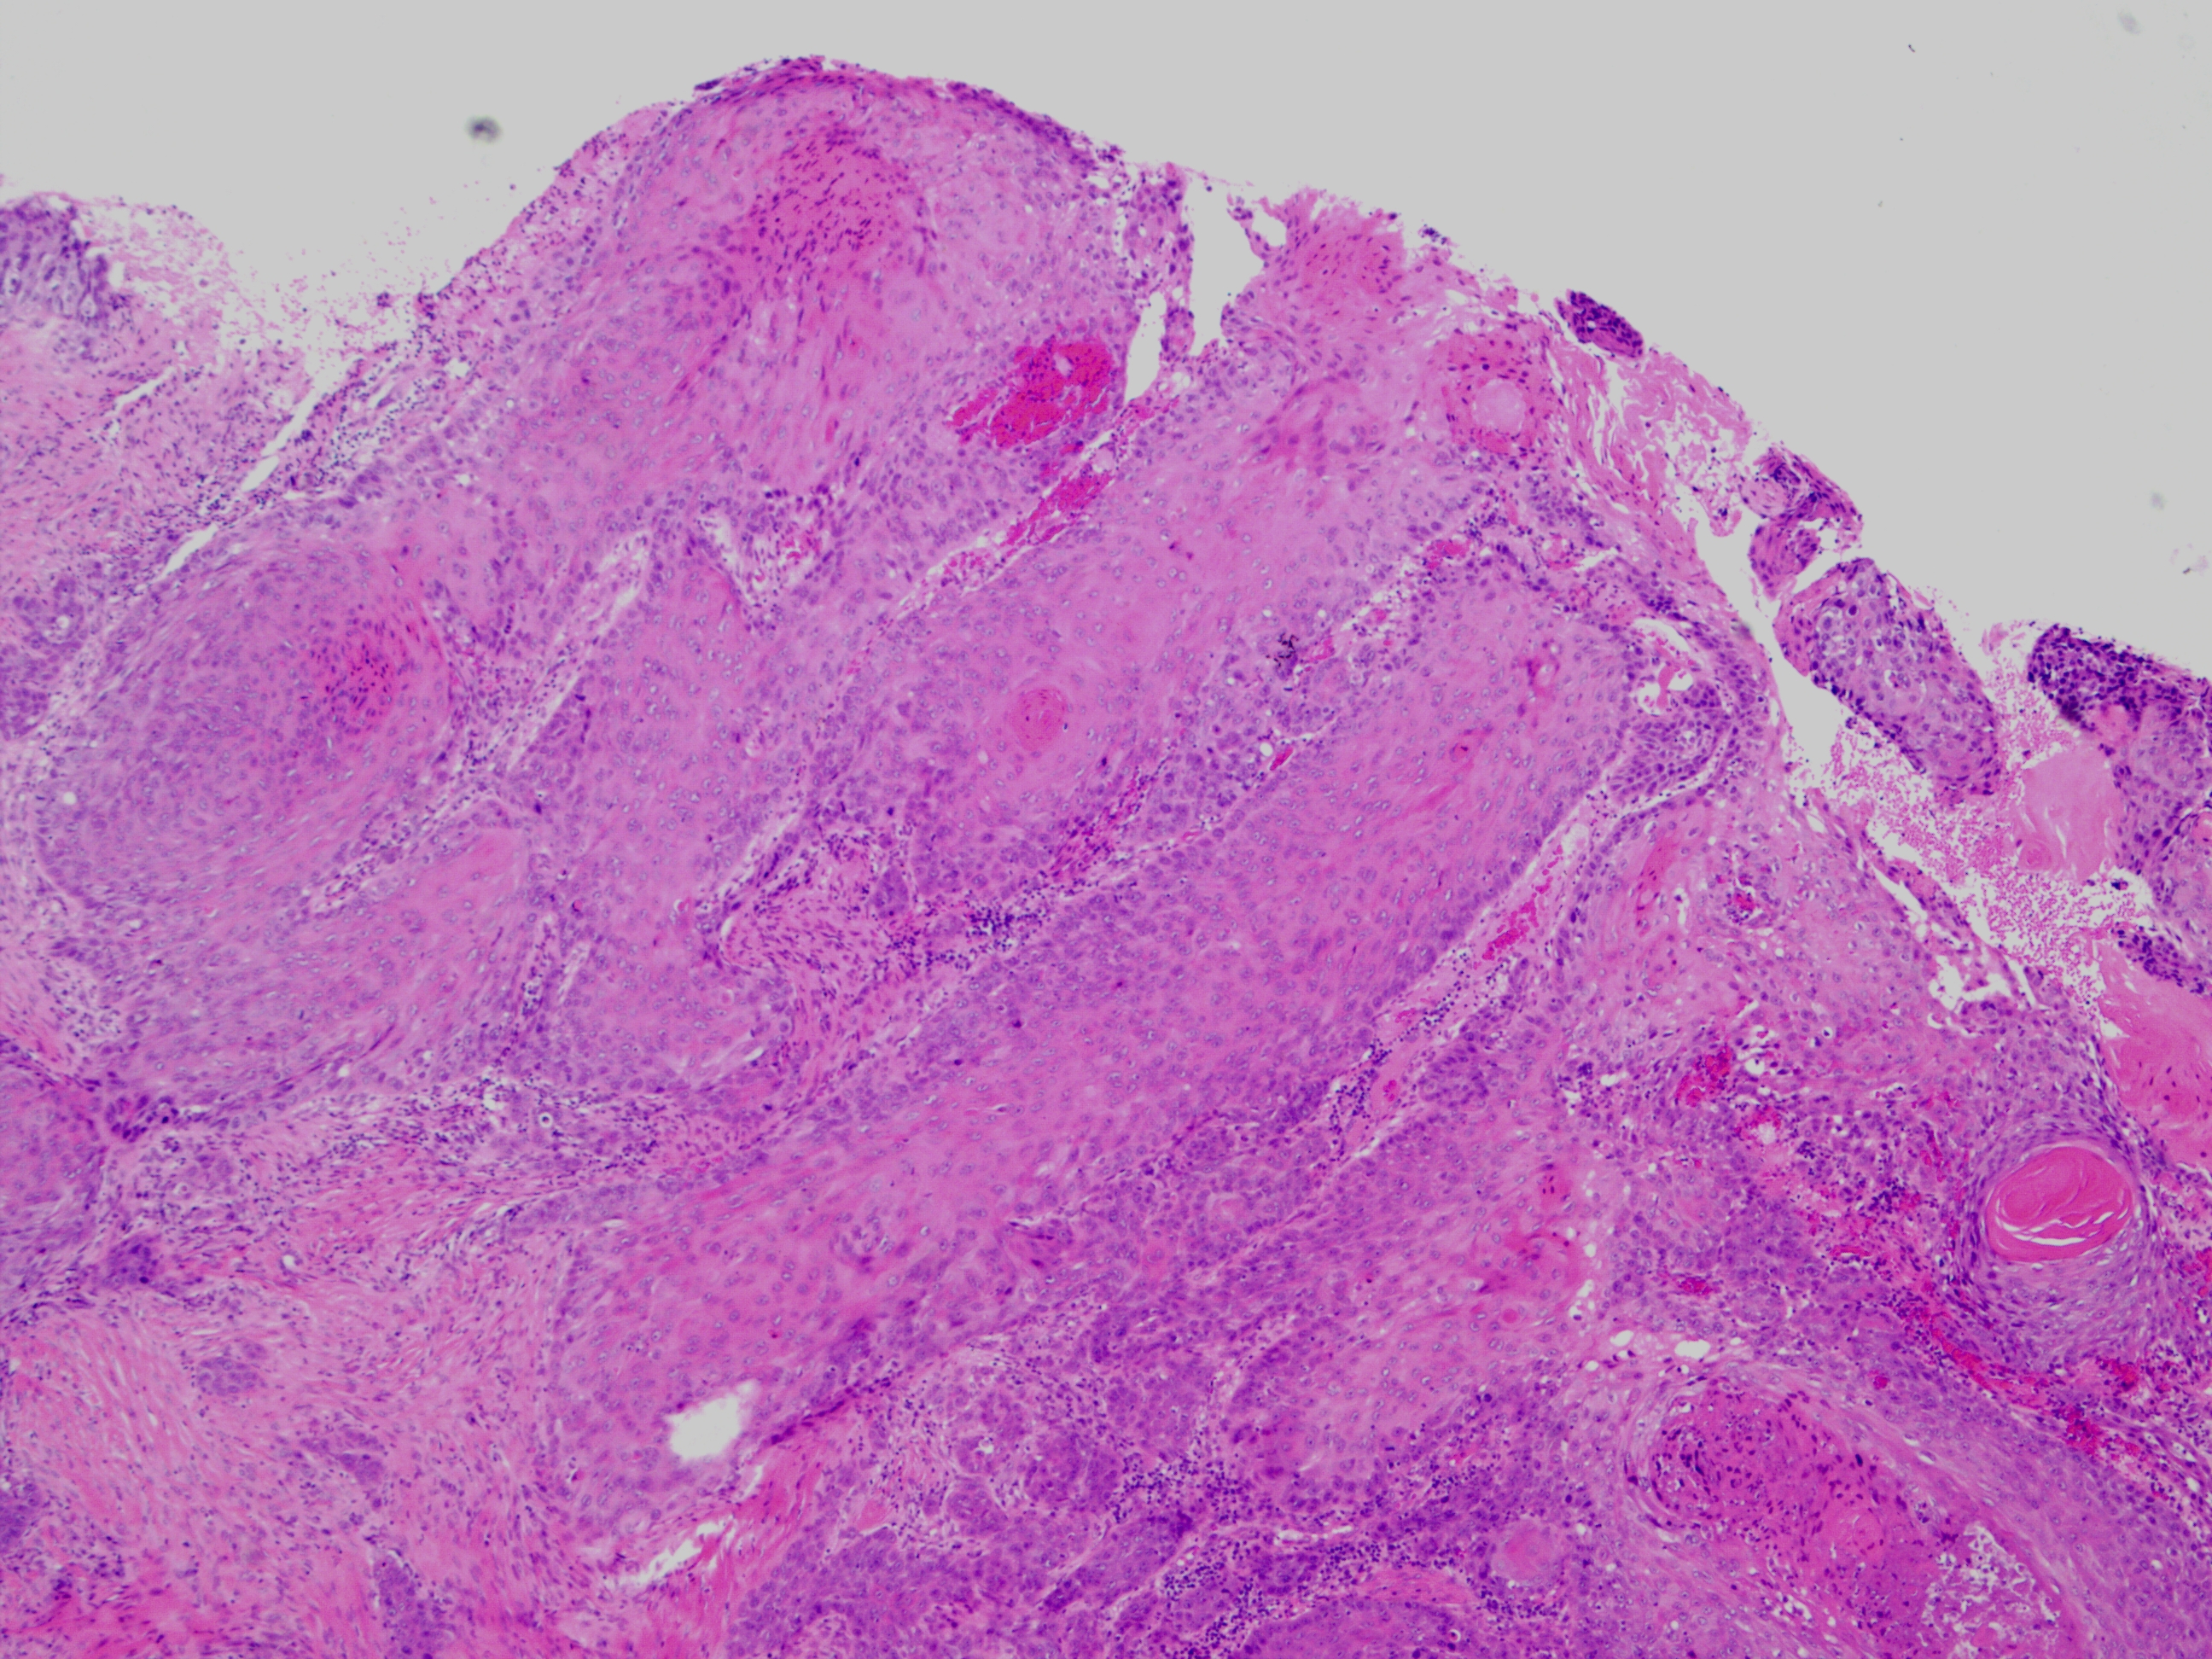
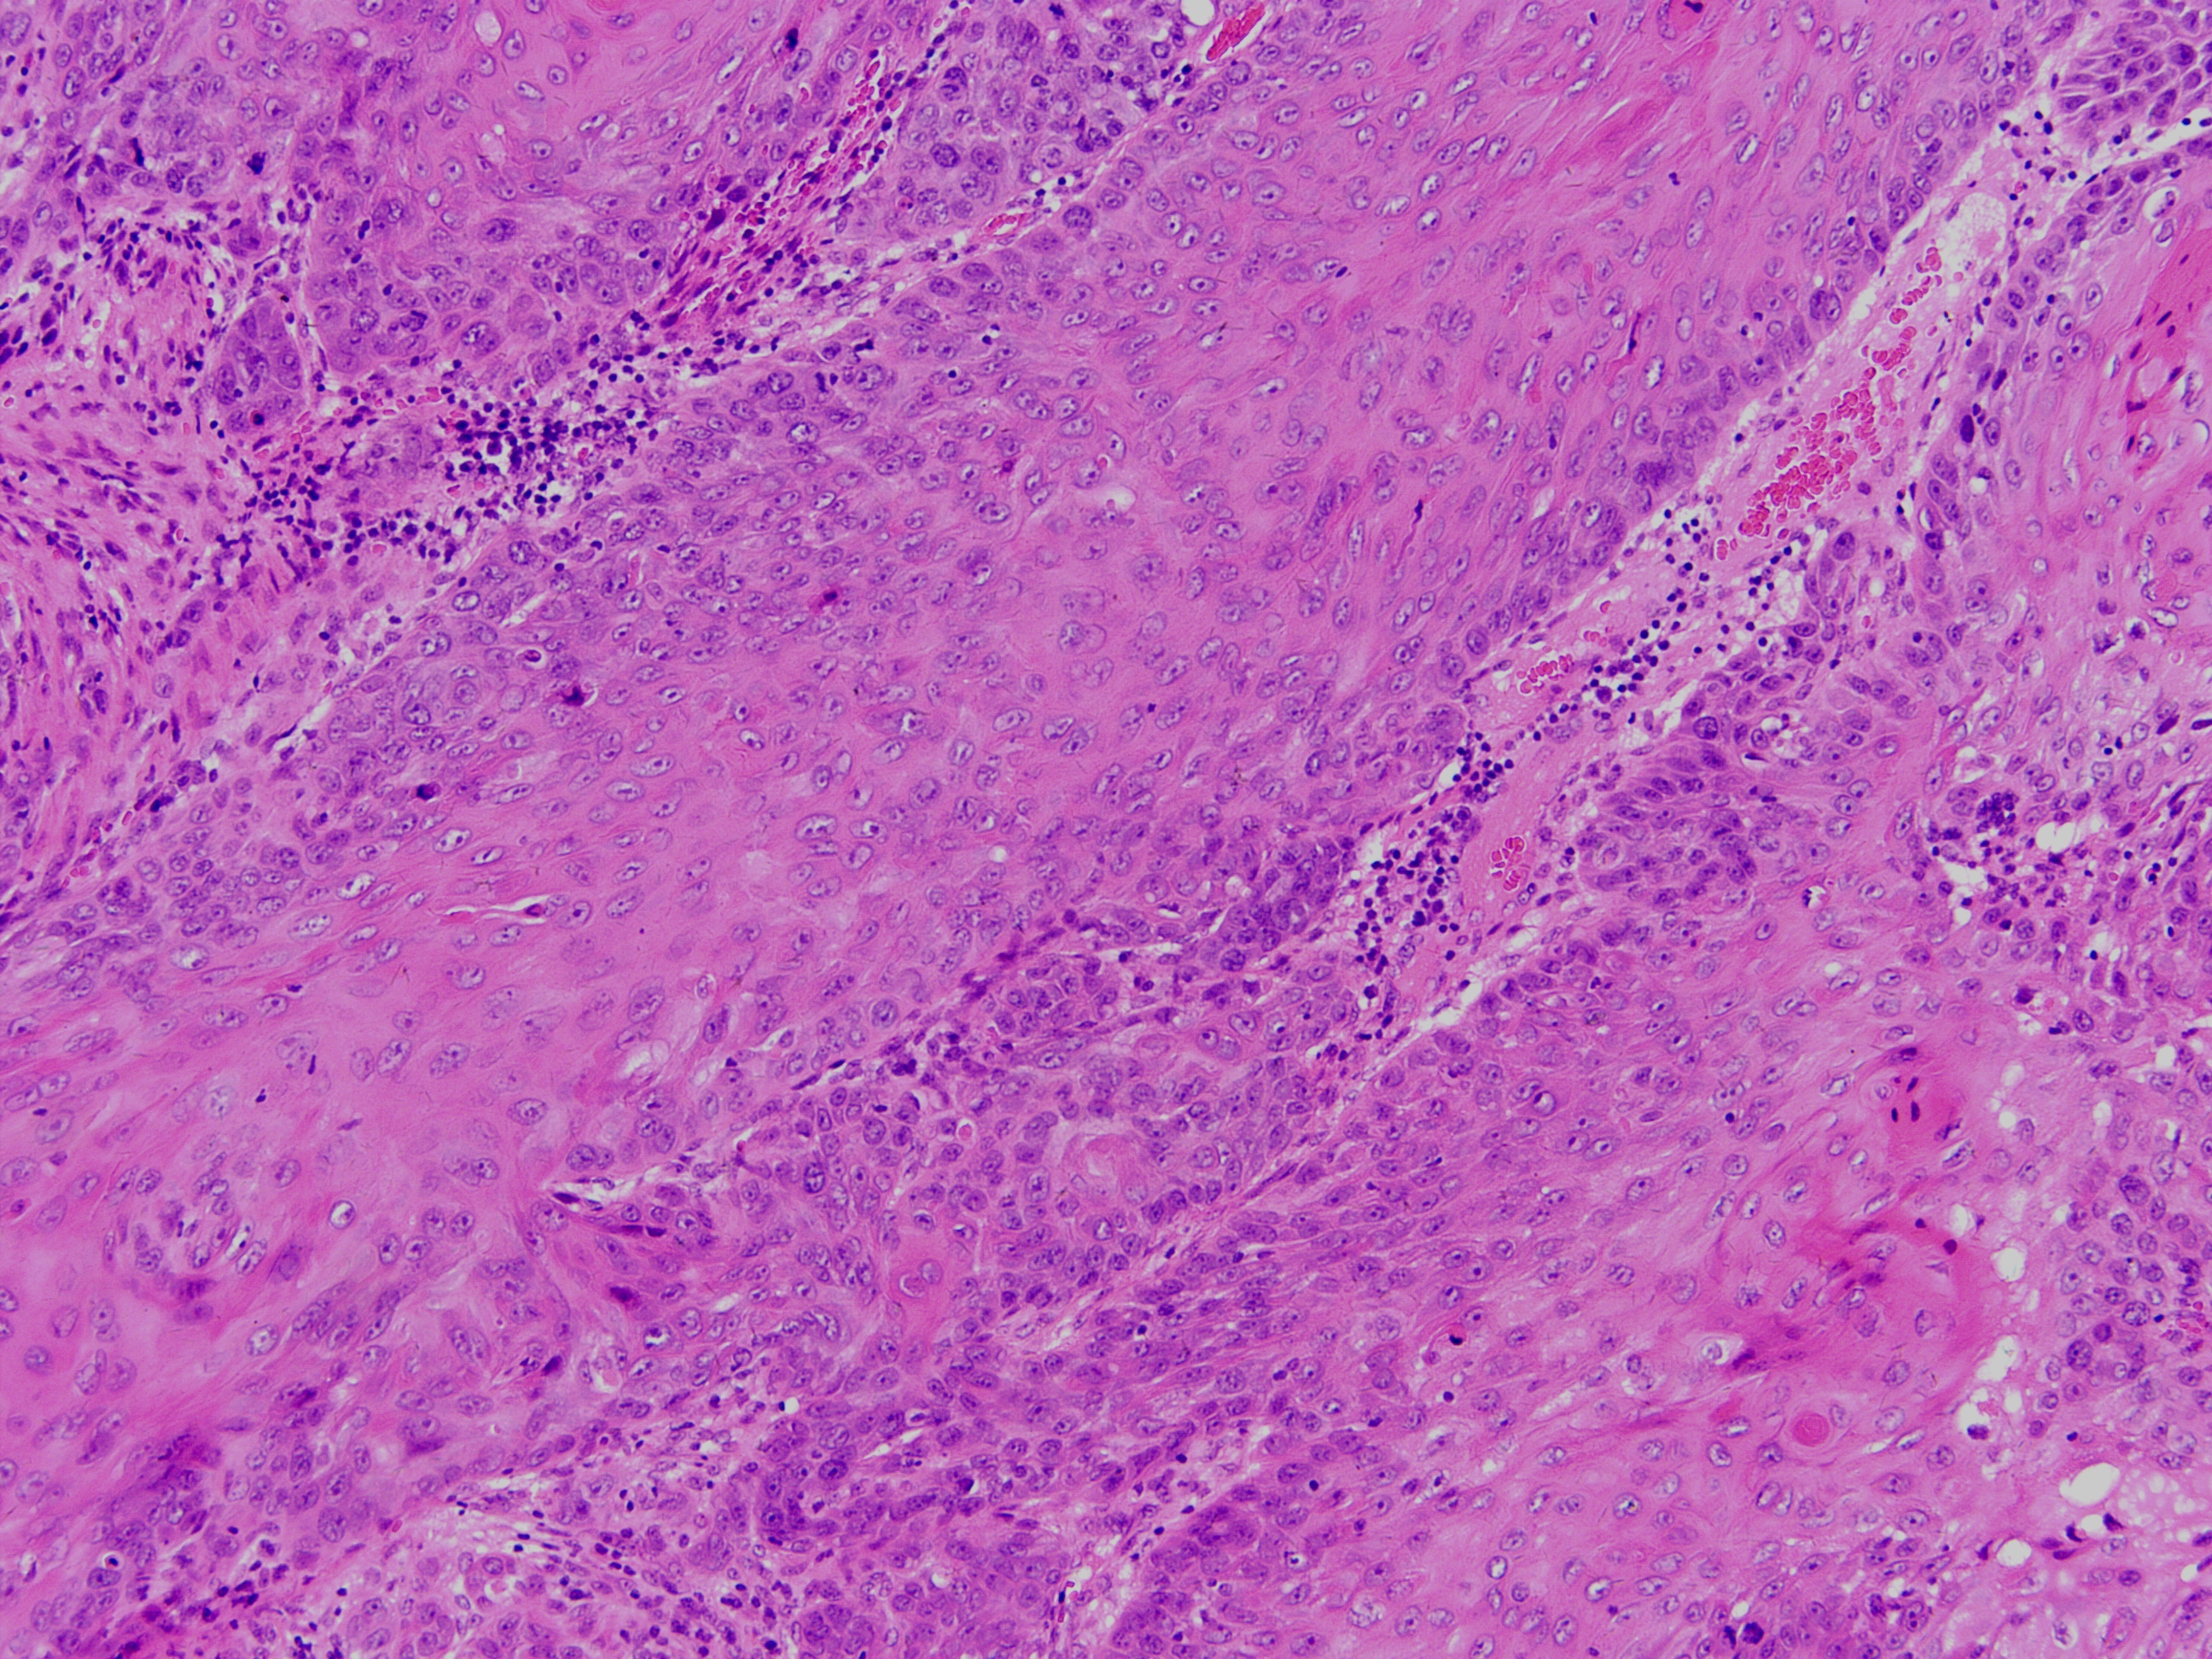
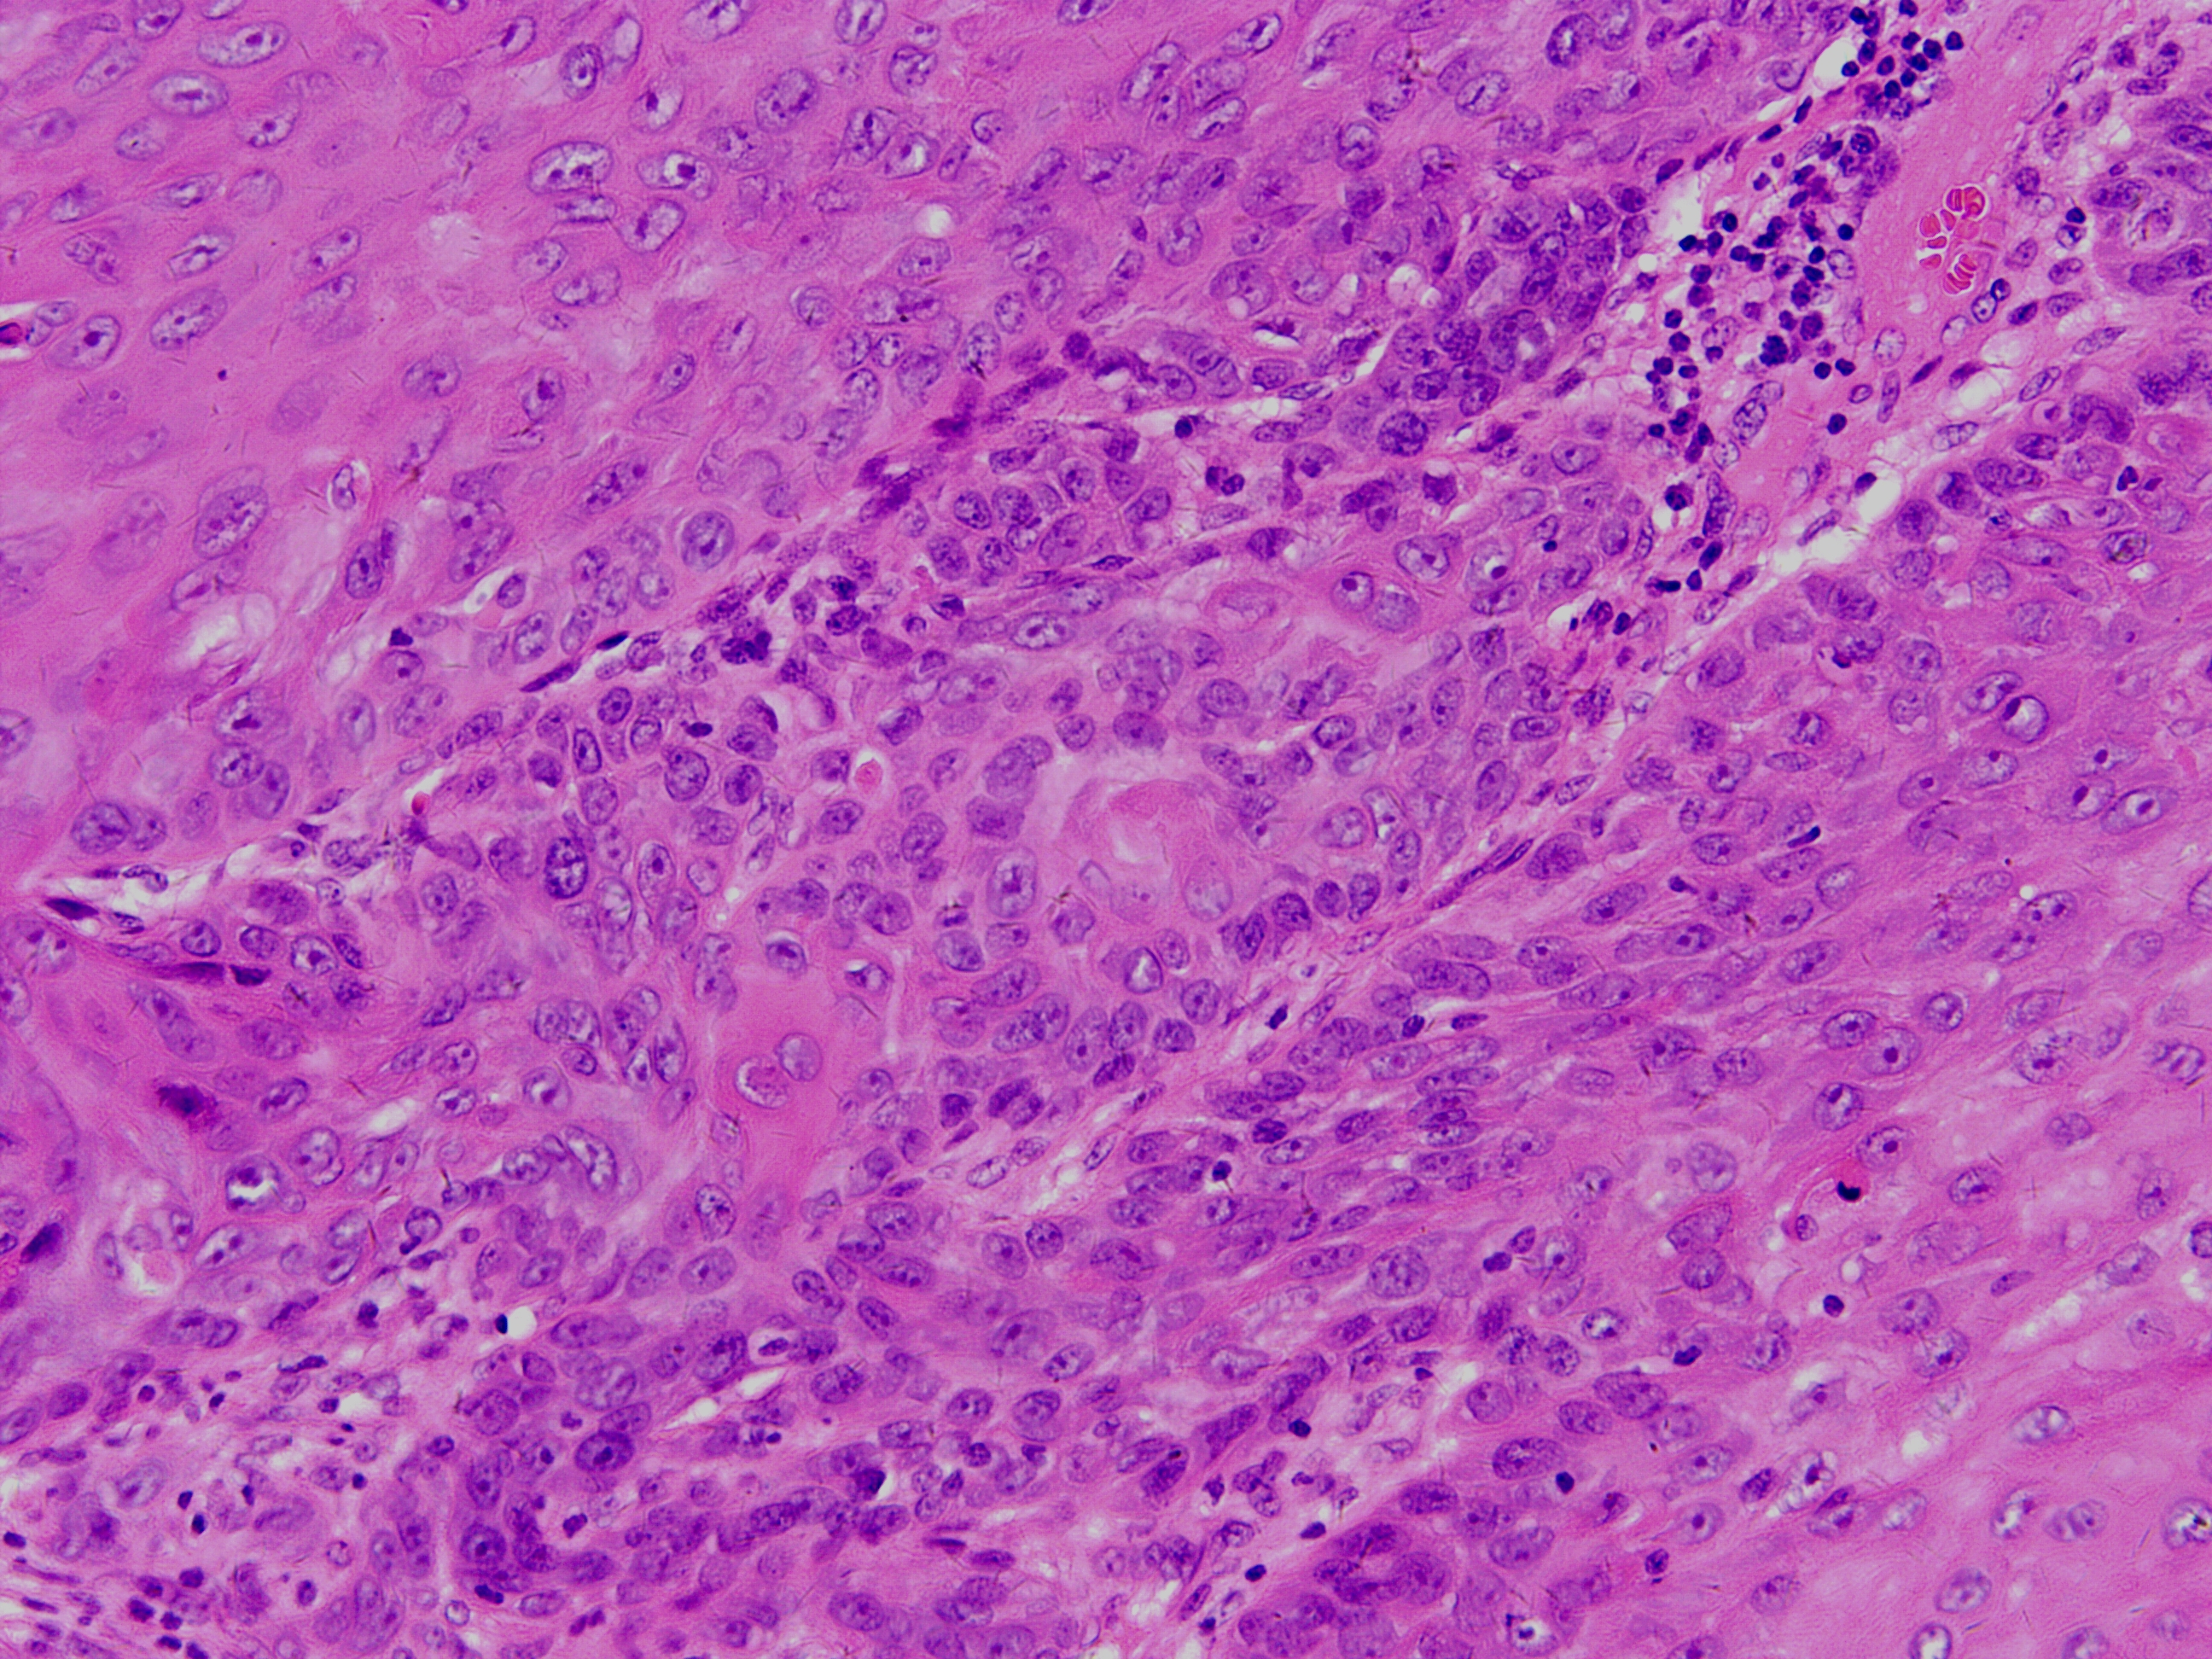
Formalin-fixed, paraffin-embedded tissue from the tongue, stained with H&E; three microscope photos from the core of the tumor with objectives of 4×, 10× and 20×, in that order.
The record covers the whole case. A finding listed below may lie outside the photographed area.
{"diagnosis": "oral squamous cell carcinoma", "differentiation": "well differentiated", "recorded_in_chart": {"perineural_invasion": false, "vascular_invasion": false, "lymph_node_metastasis": false, "resection_margin": "clear of tumor"}}